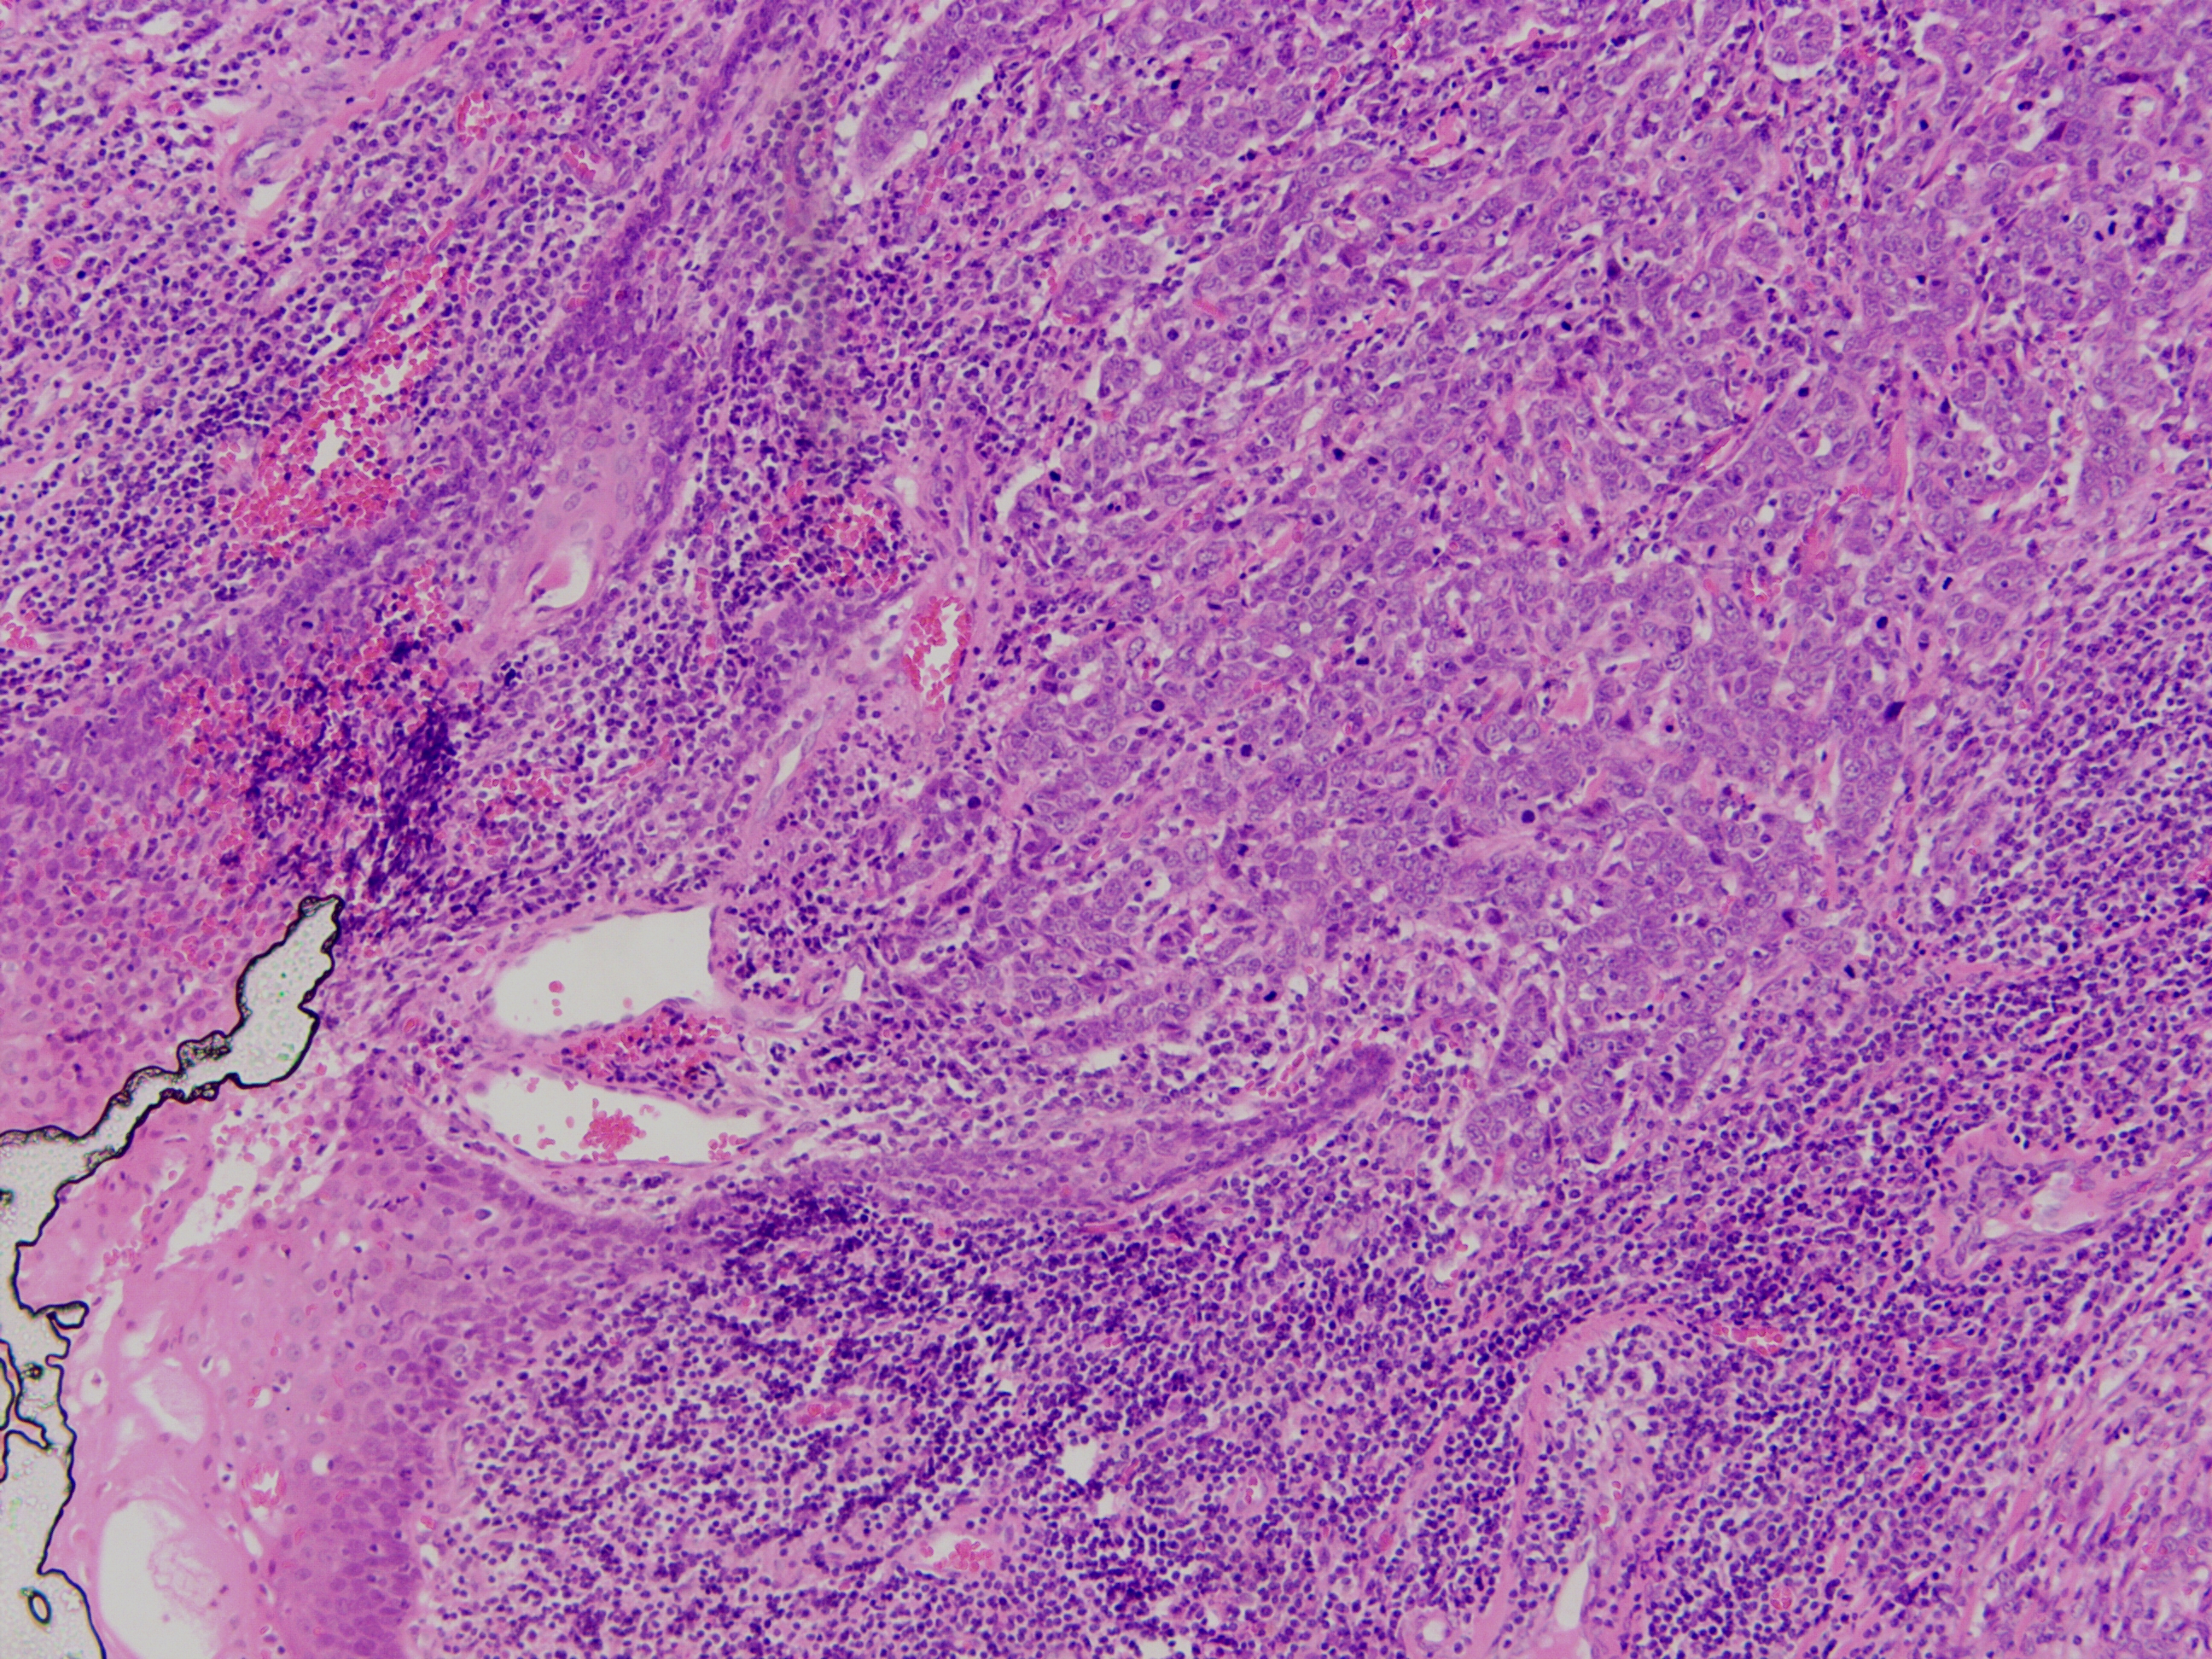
(H&E, 10x objective)
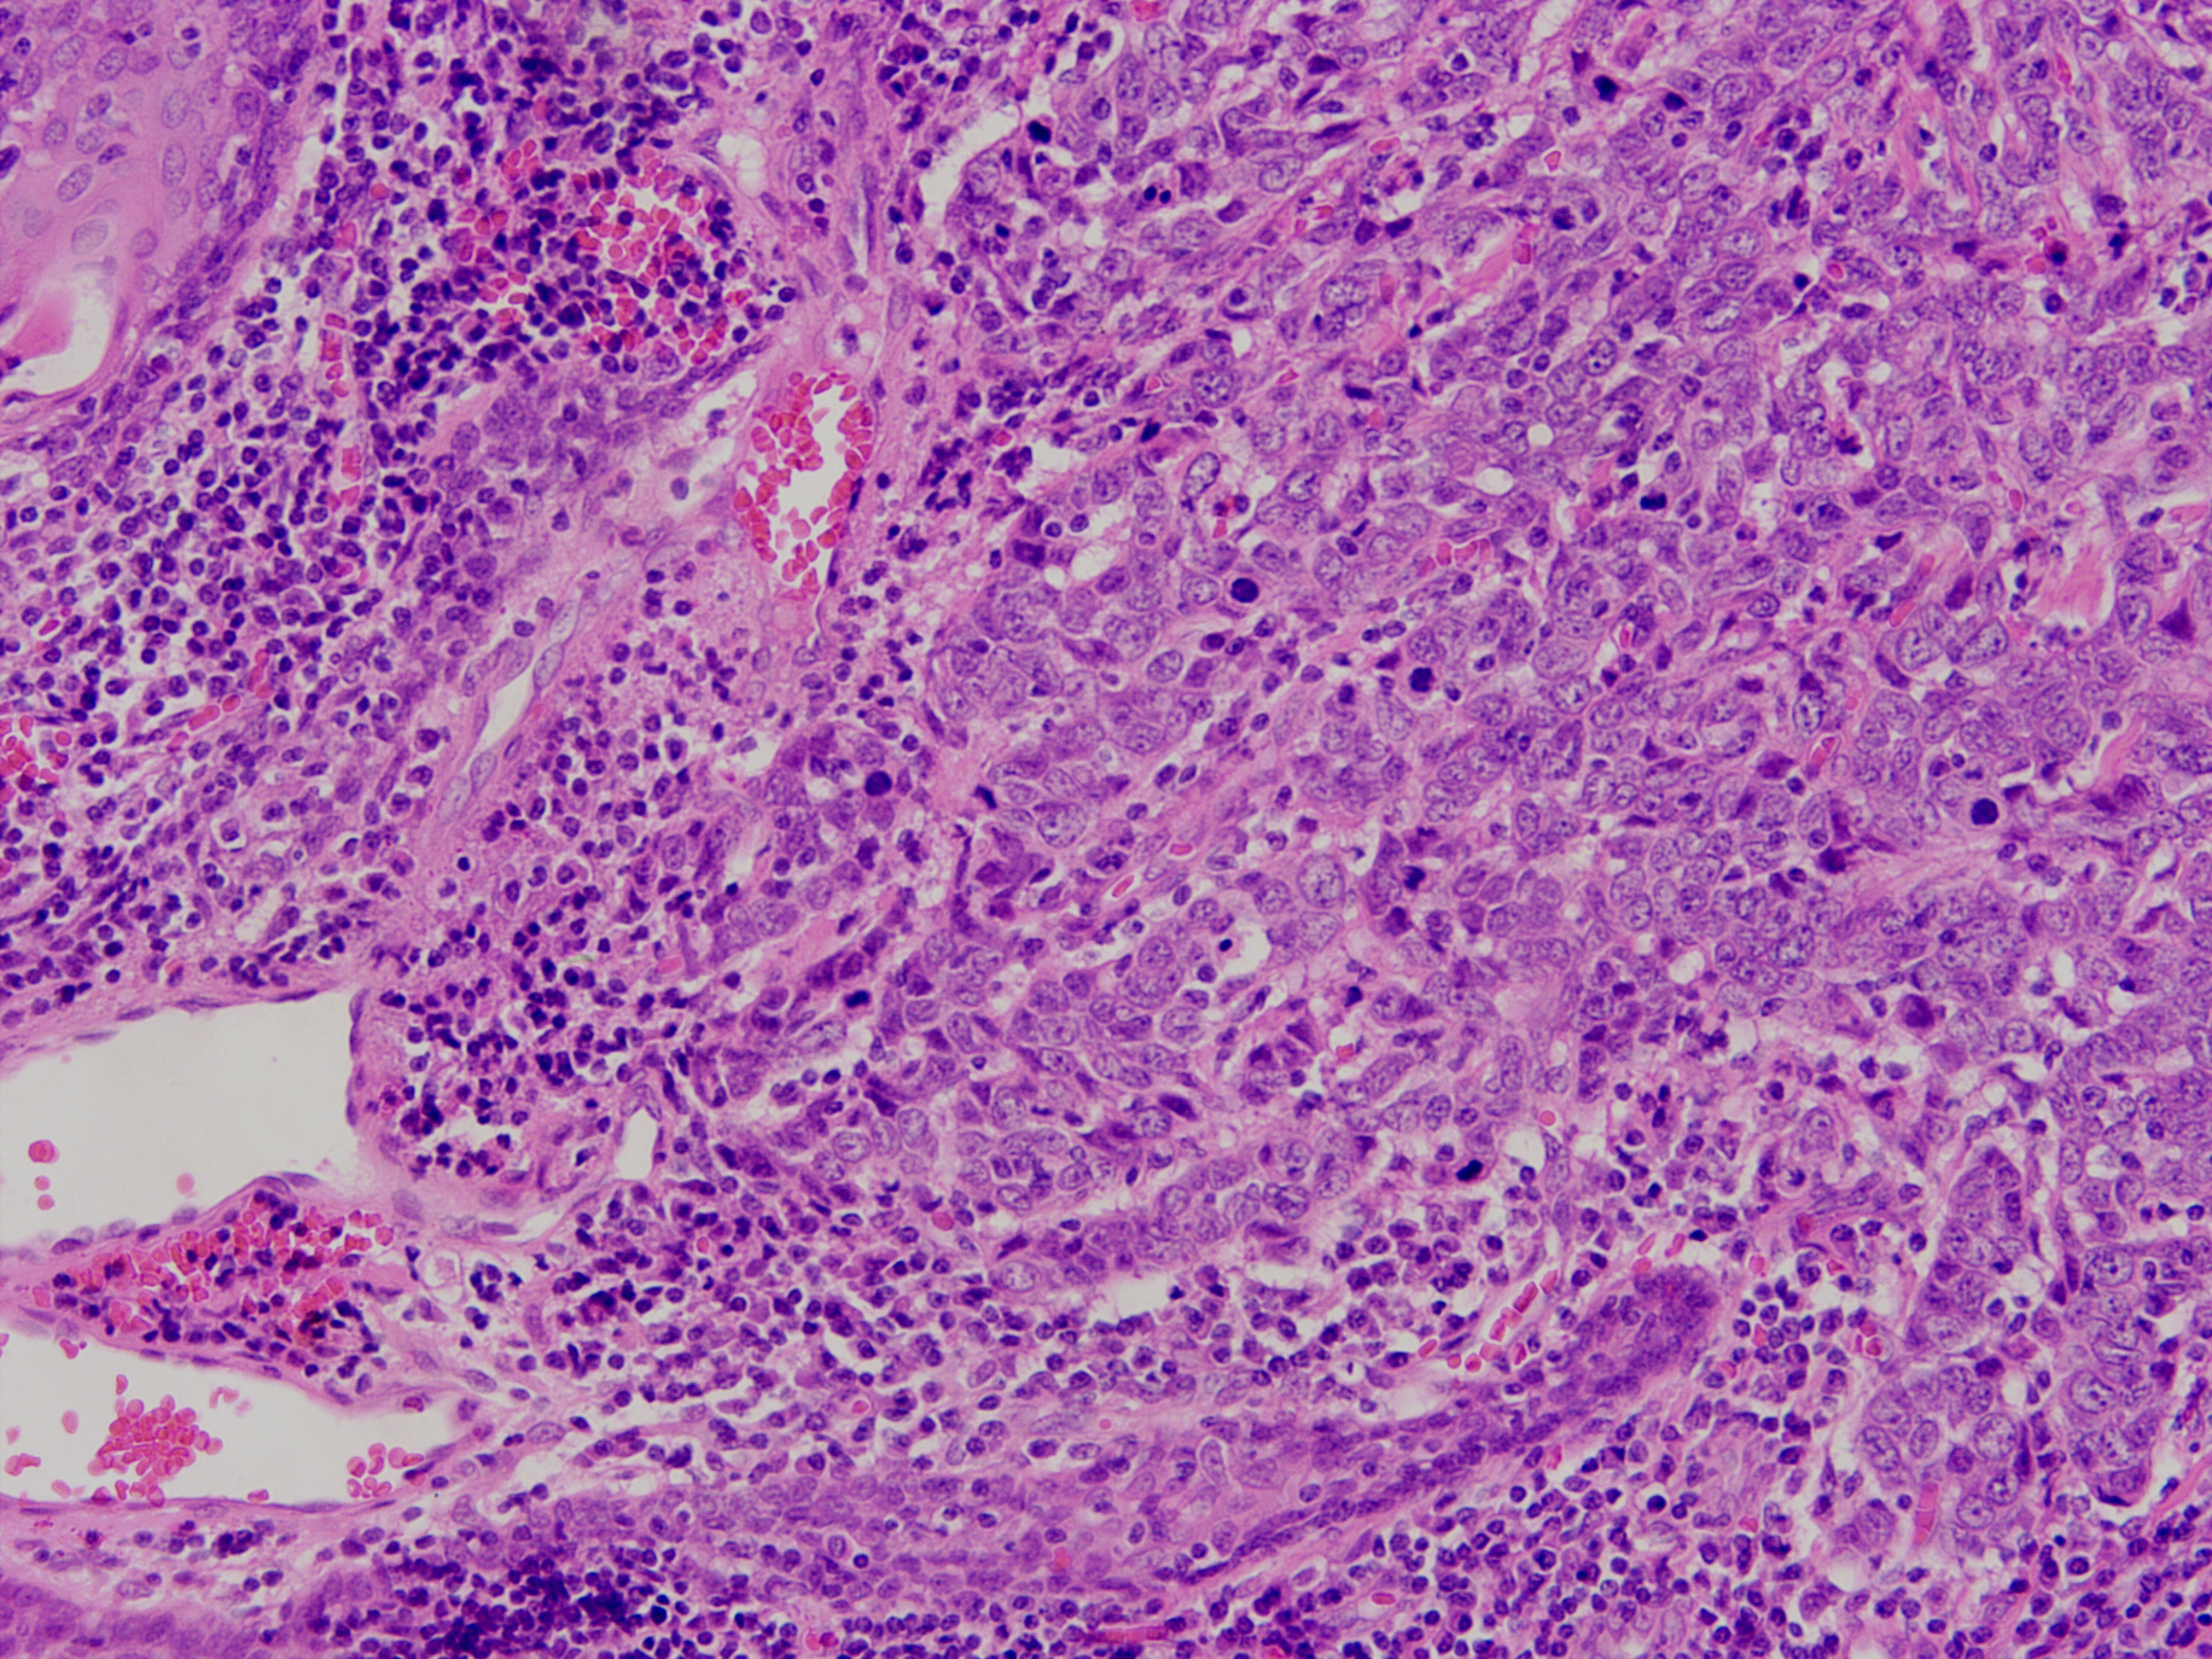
(H&E, 20x objective)
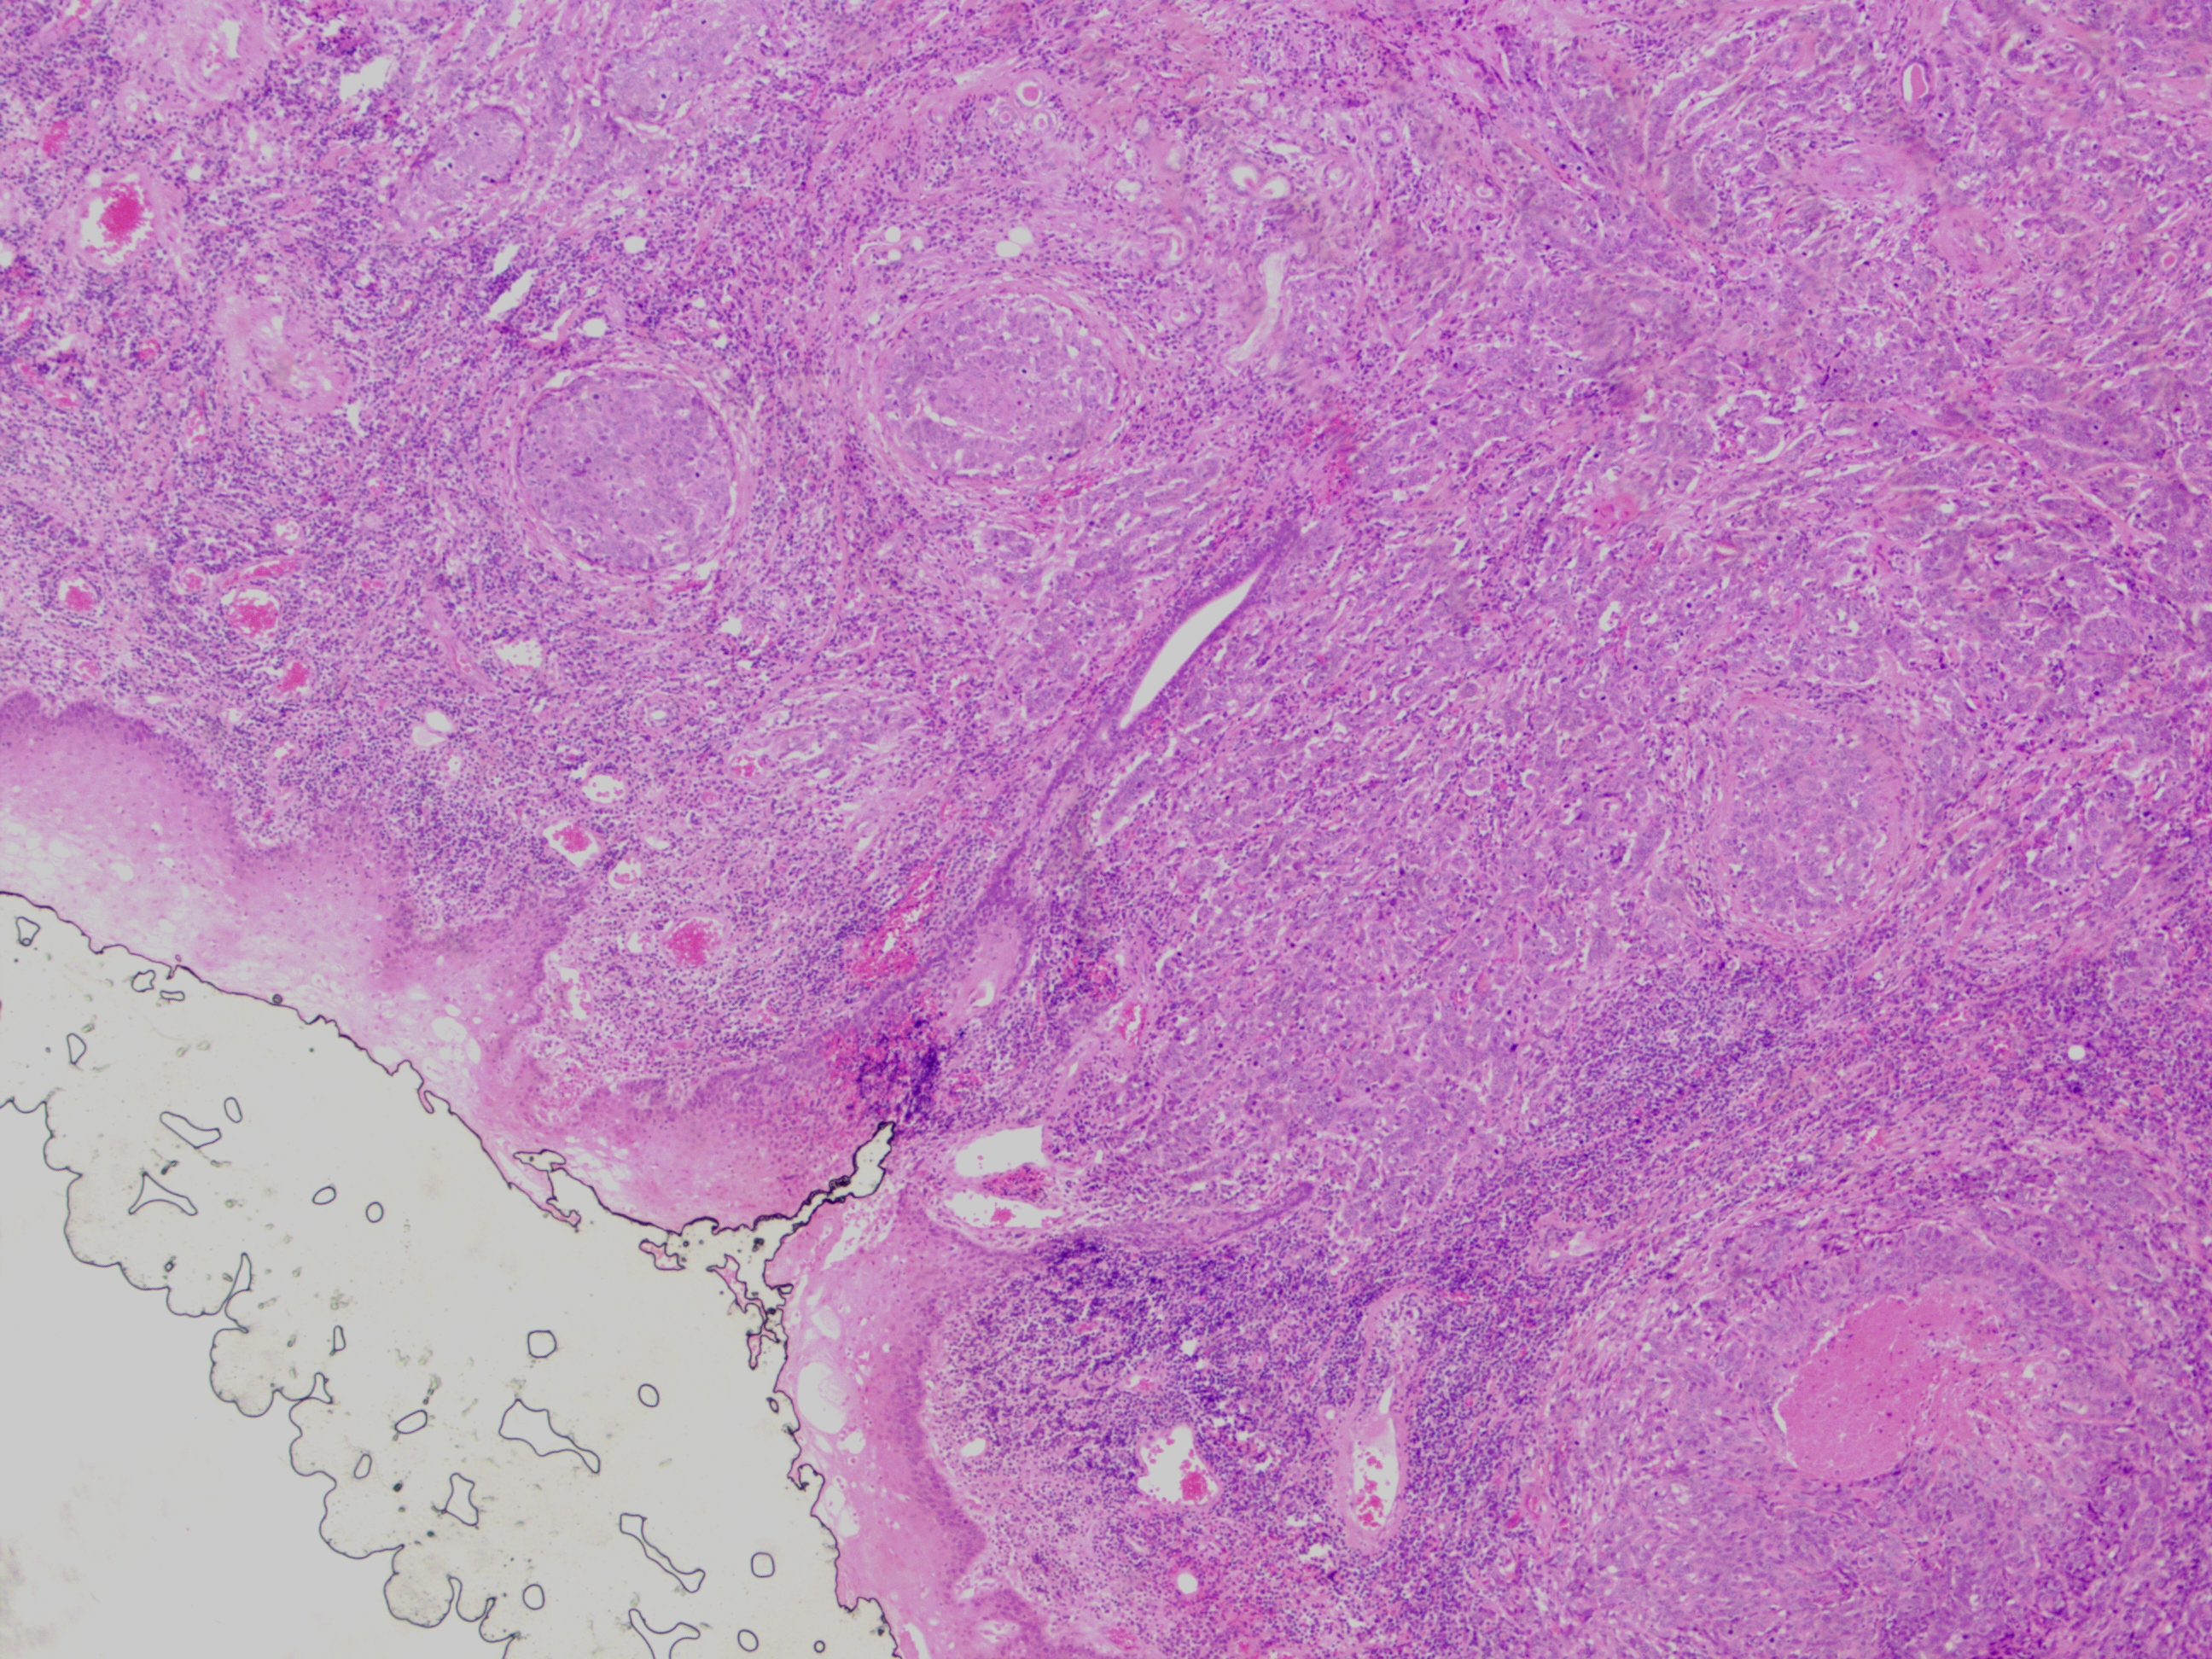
(H&E, 4x objective)
H&E-stained tissue from a patient who had surgery for a lesion of the oropharynx or palate. The photos show the lesion.
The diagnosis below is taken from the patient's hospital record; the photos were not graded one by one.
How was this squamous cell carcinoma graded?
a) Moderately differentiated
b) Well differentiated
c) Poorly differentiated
Answer: c) Poorly differentiated.